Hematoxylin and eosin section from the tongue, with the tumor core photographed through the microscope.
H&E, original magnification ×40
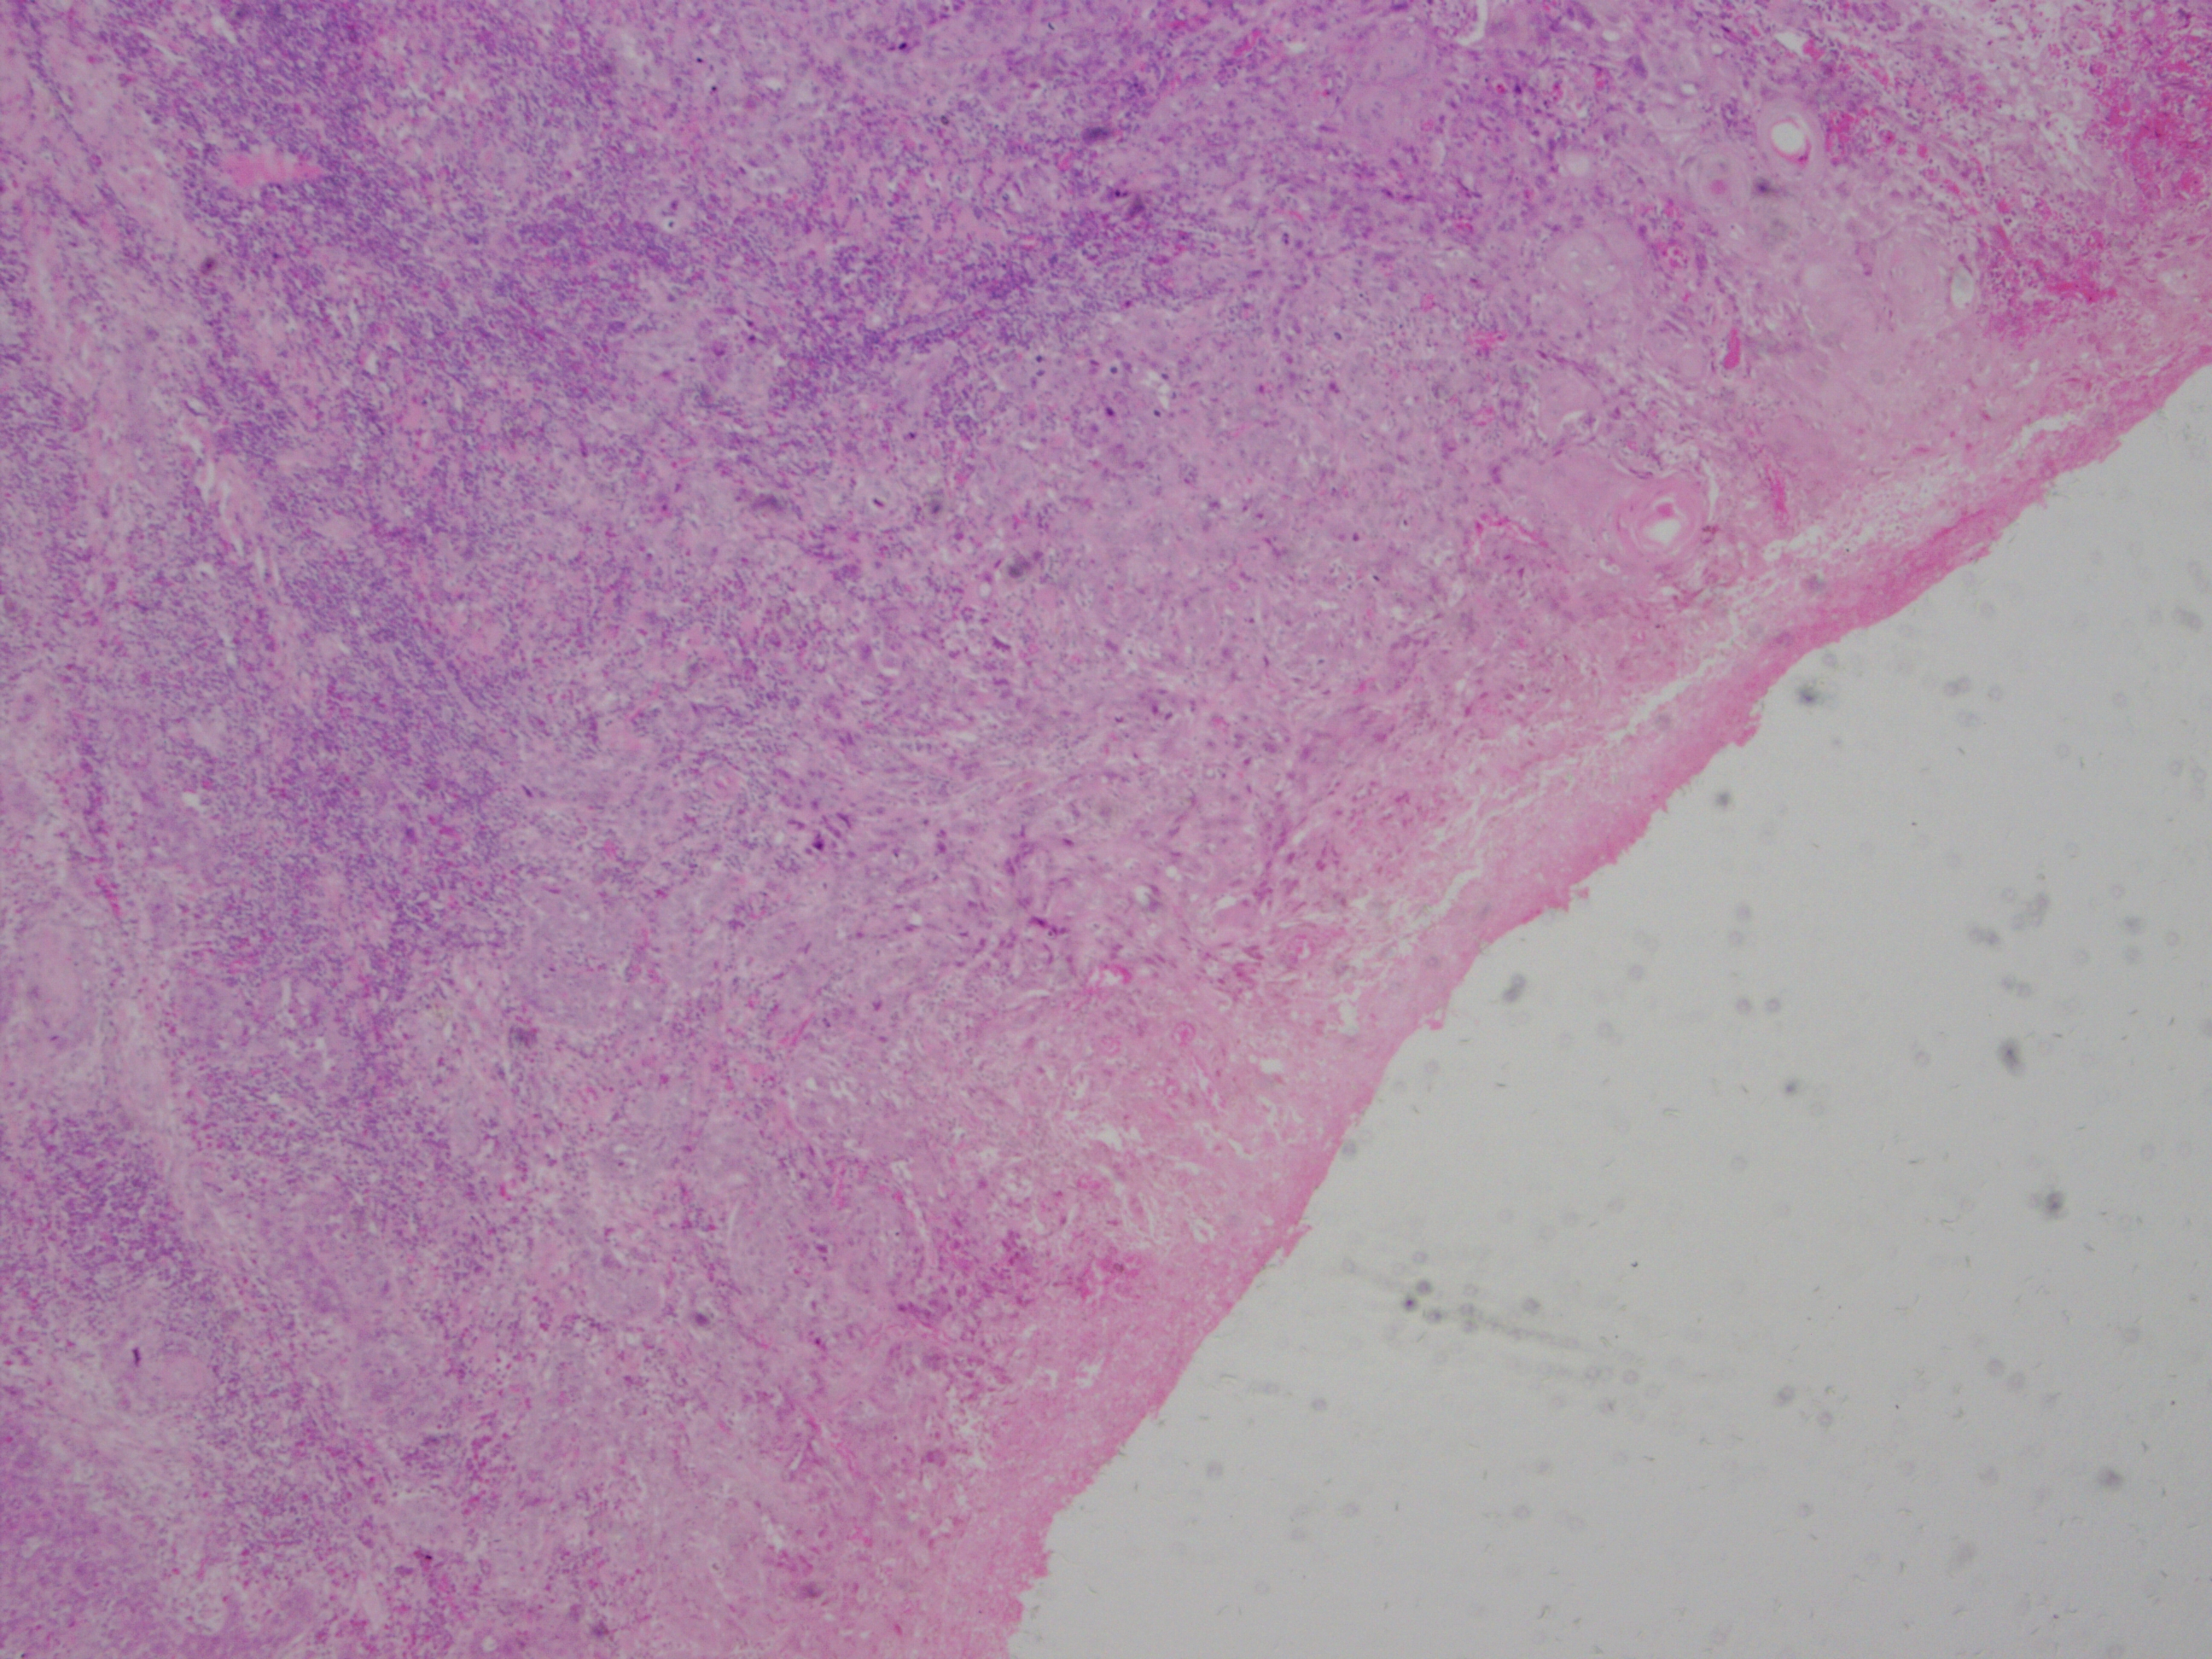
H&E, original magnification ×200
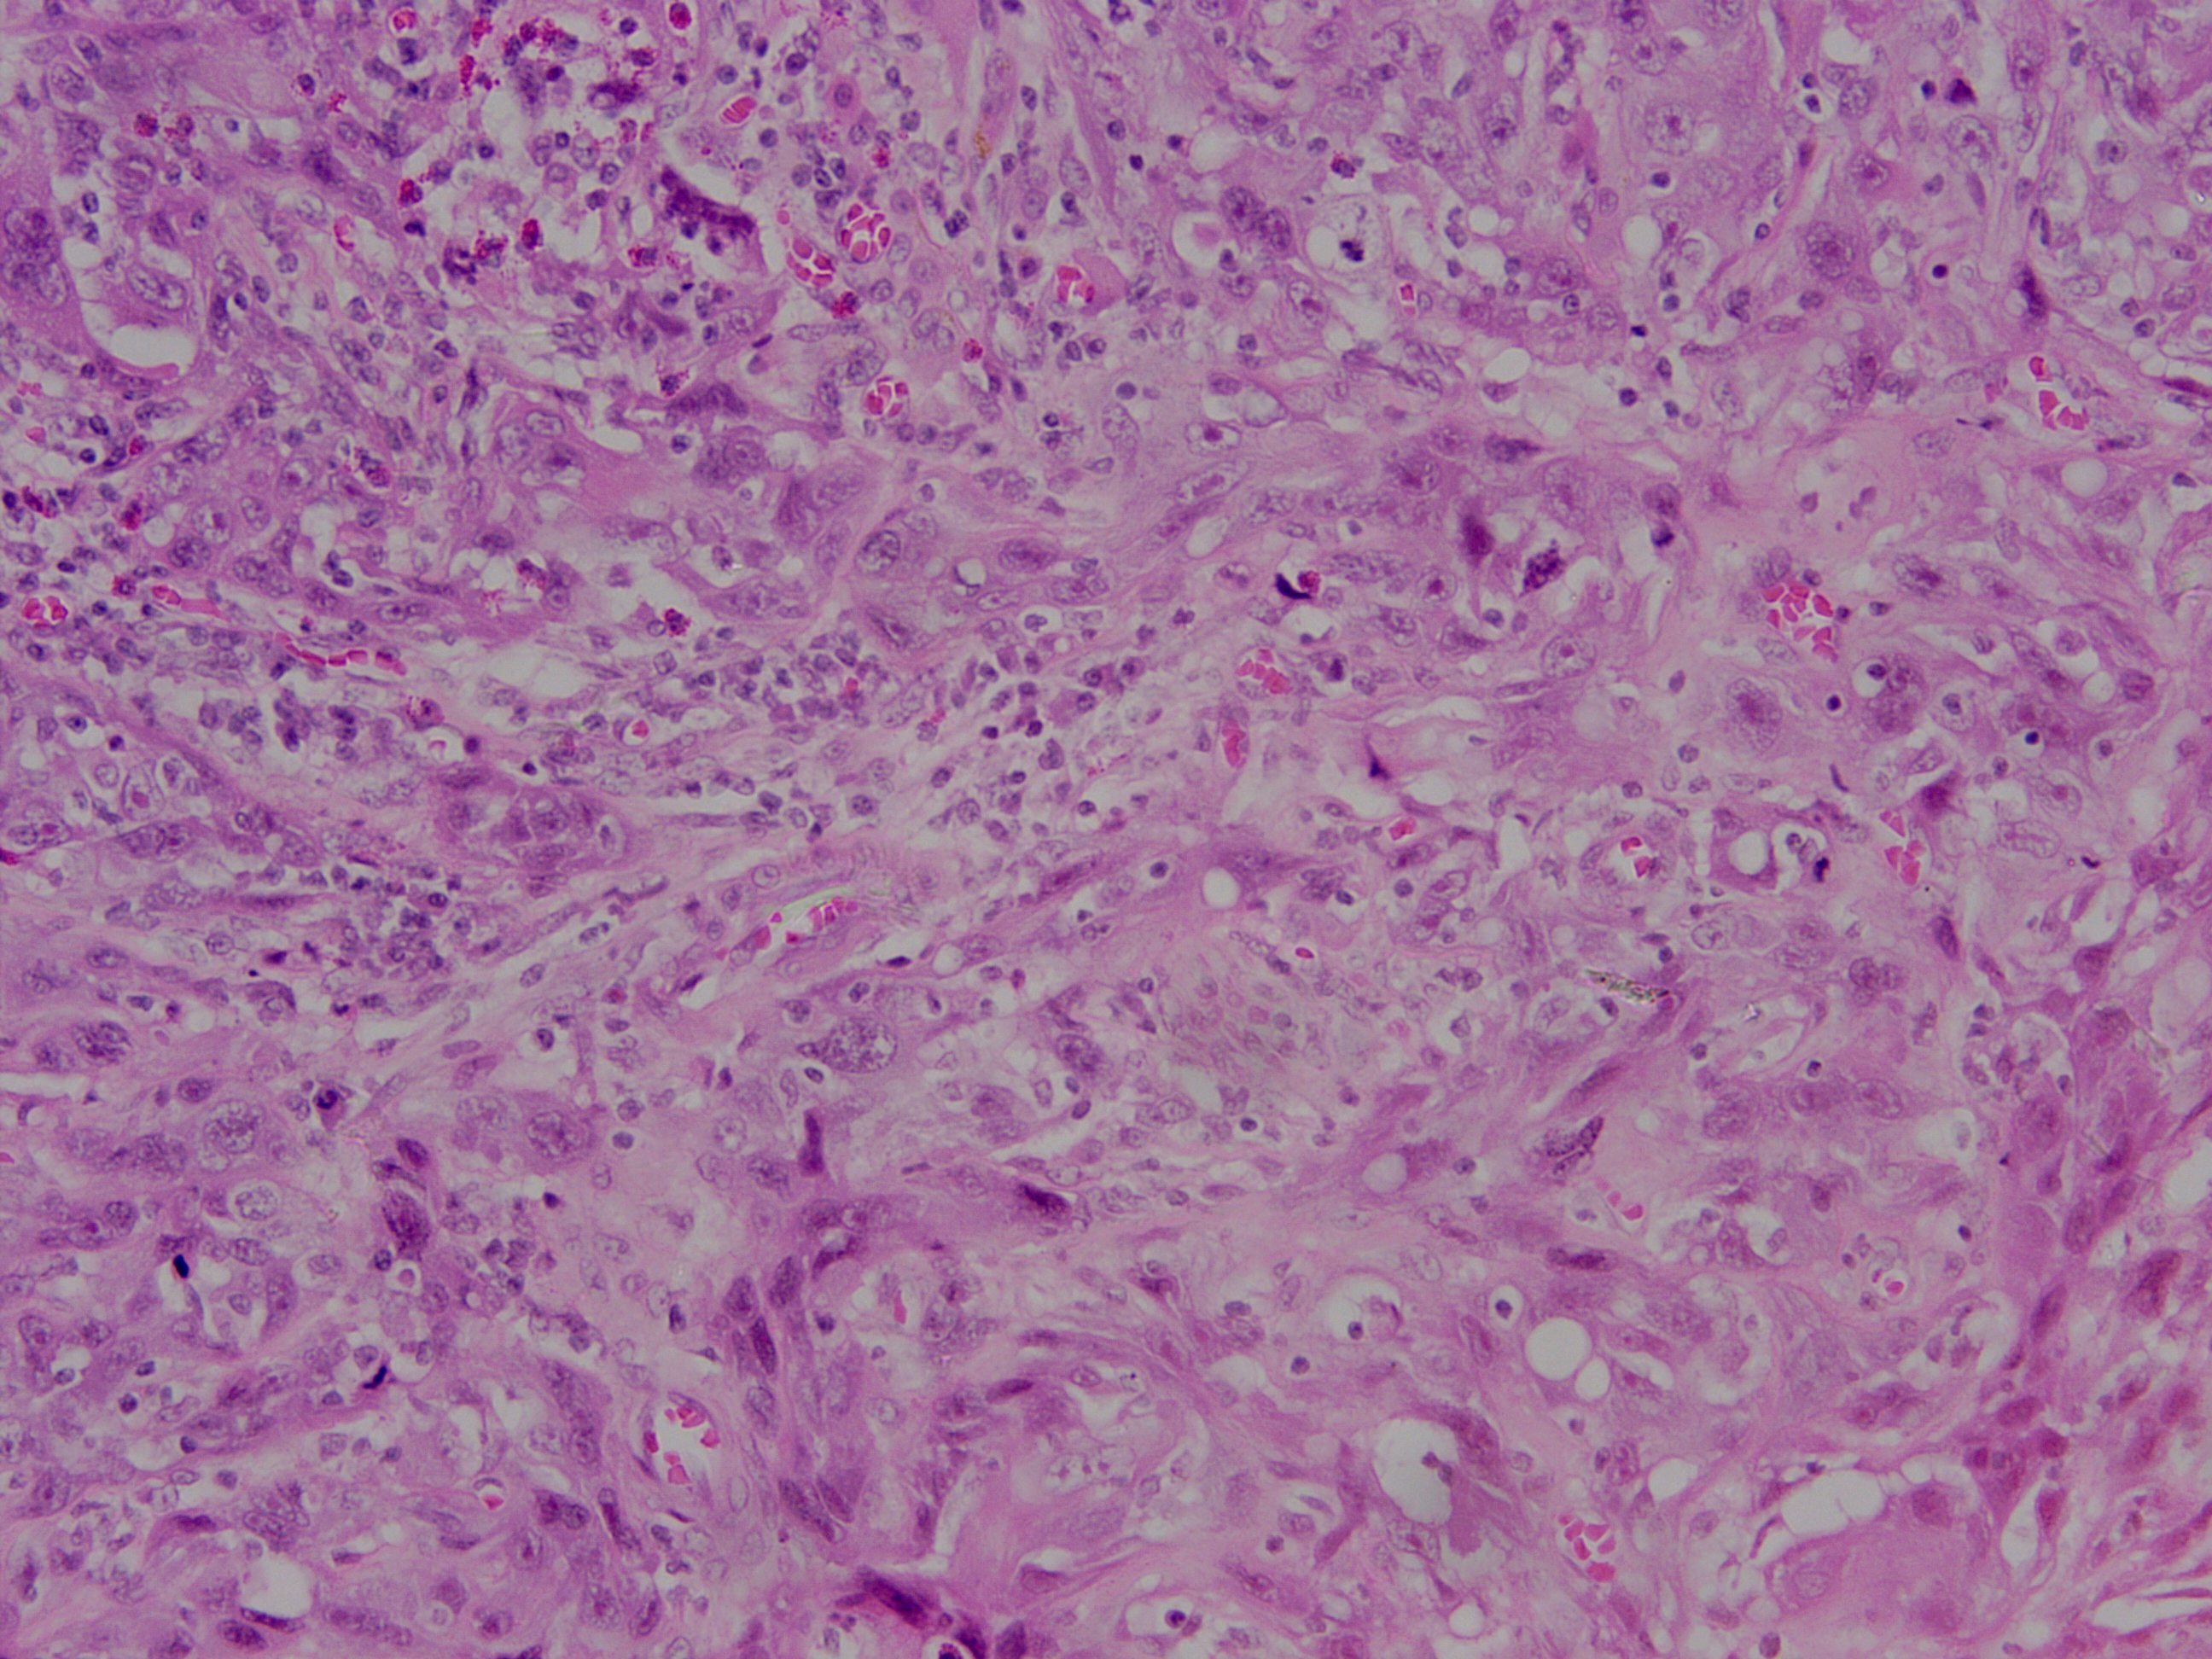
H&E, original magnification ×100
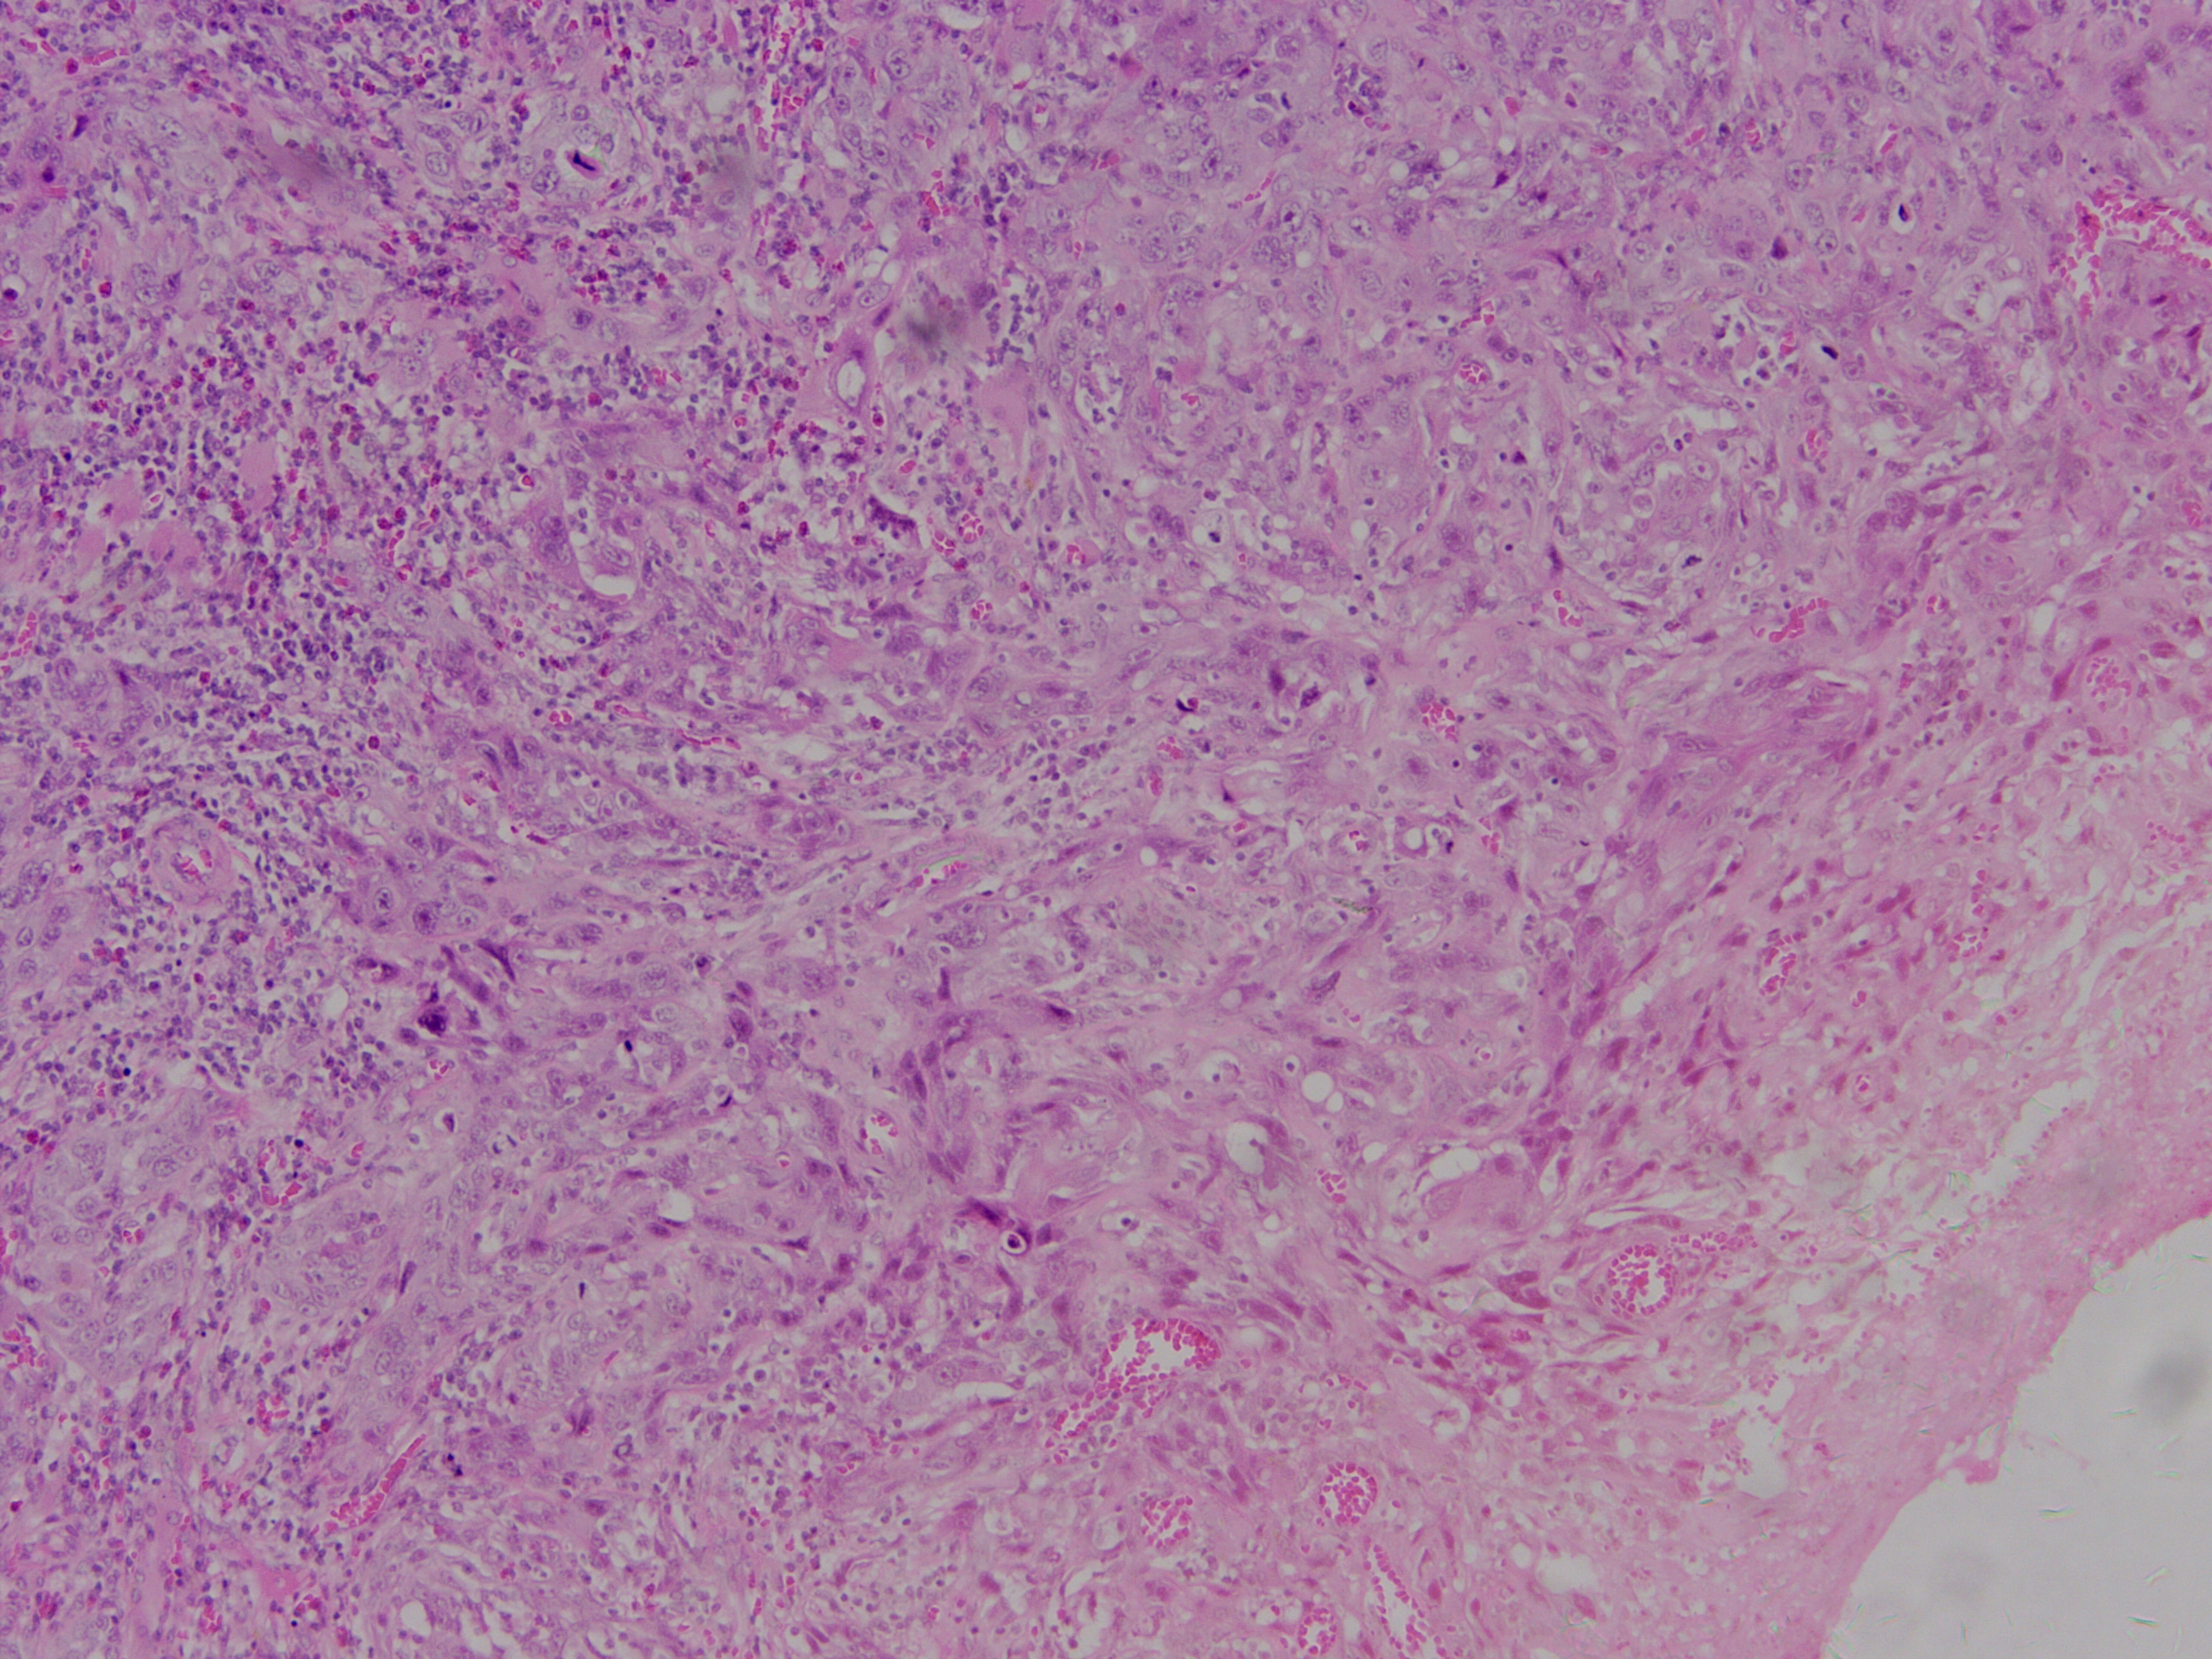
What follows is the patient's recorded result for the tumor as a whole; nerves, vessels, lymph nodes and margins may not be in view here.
Pathology gave a diagnosis of squamous cell carcinoma, moderately differentiated. Recorded findings include perineural invasion and lymph node metastasis. The record does not list vascular invasion. The record gives the resection margin as clear of tumor.